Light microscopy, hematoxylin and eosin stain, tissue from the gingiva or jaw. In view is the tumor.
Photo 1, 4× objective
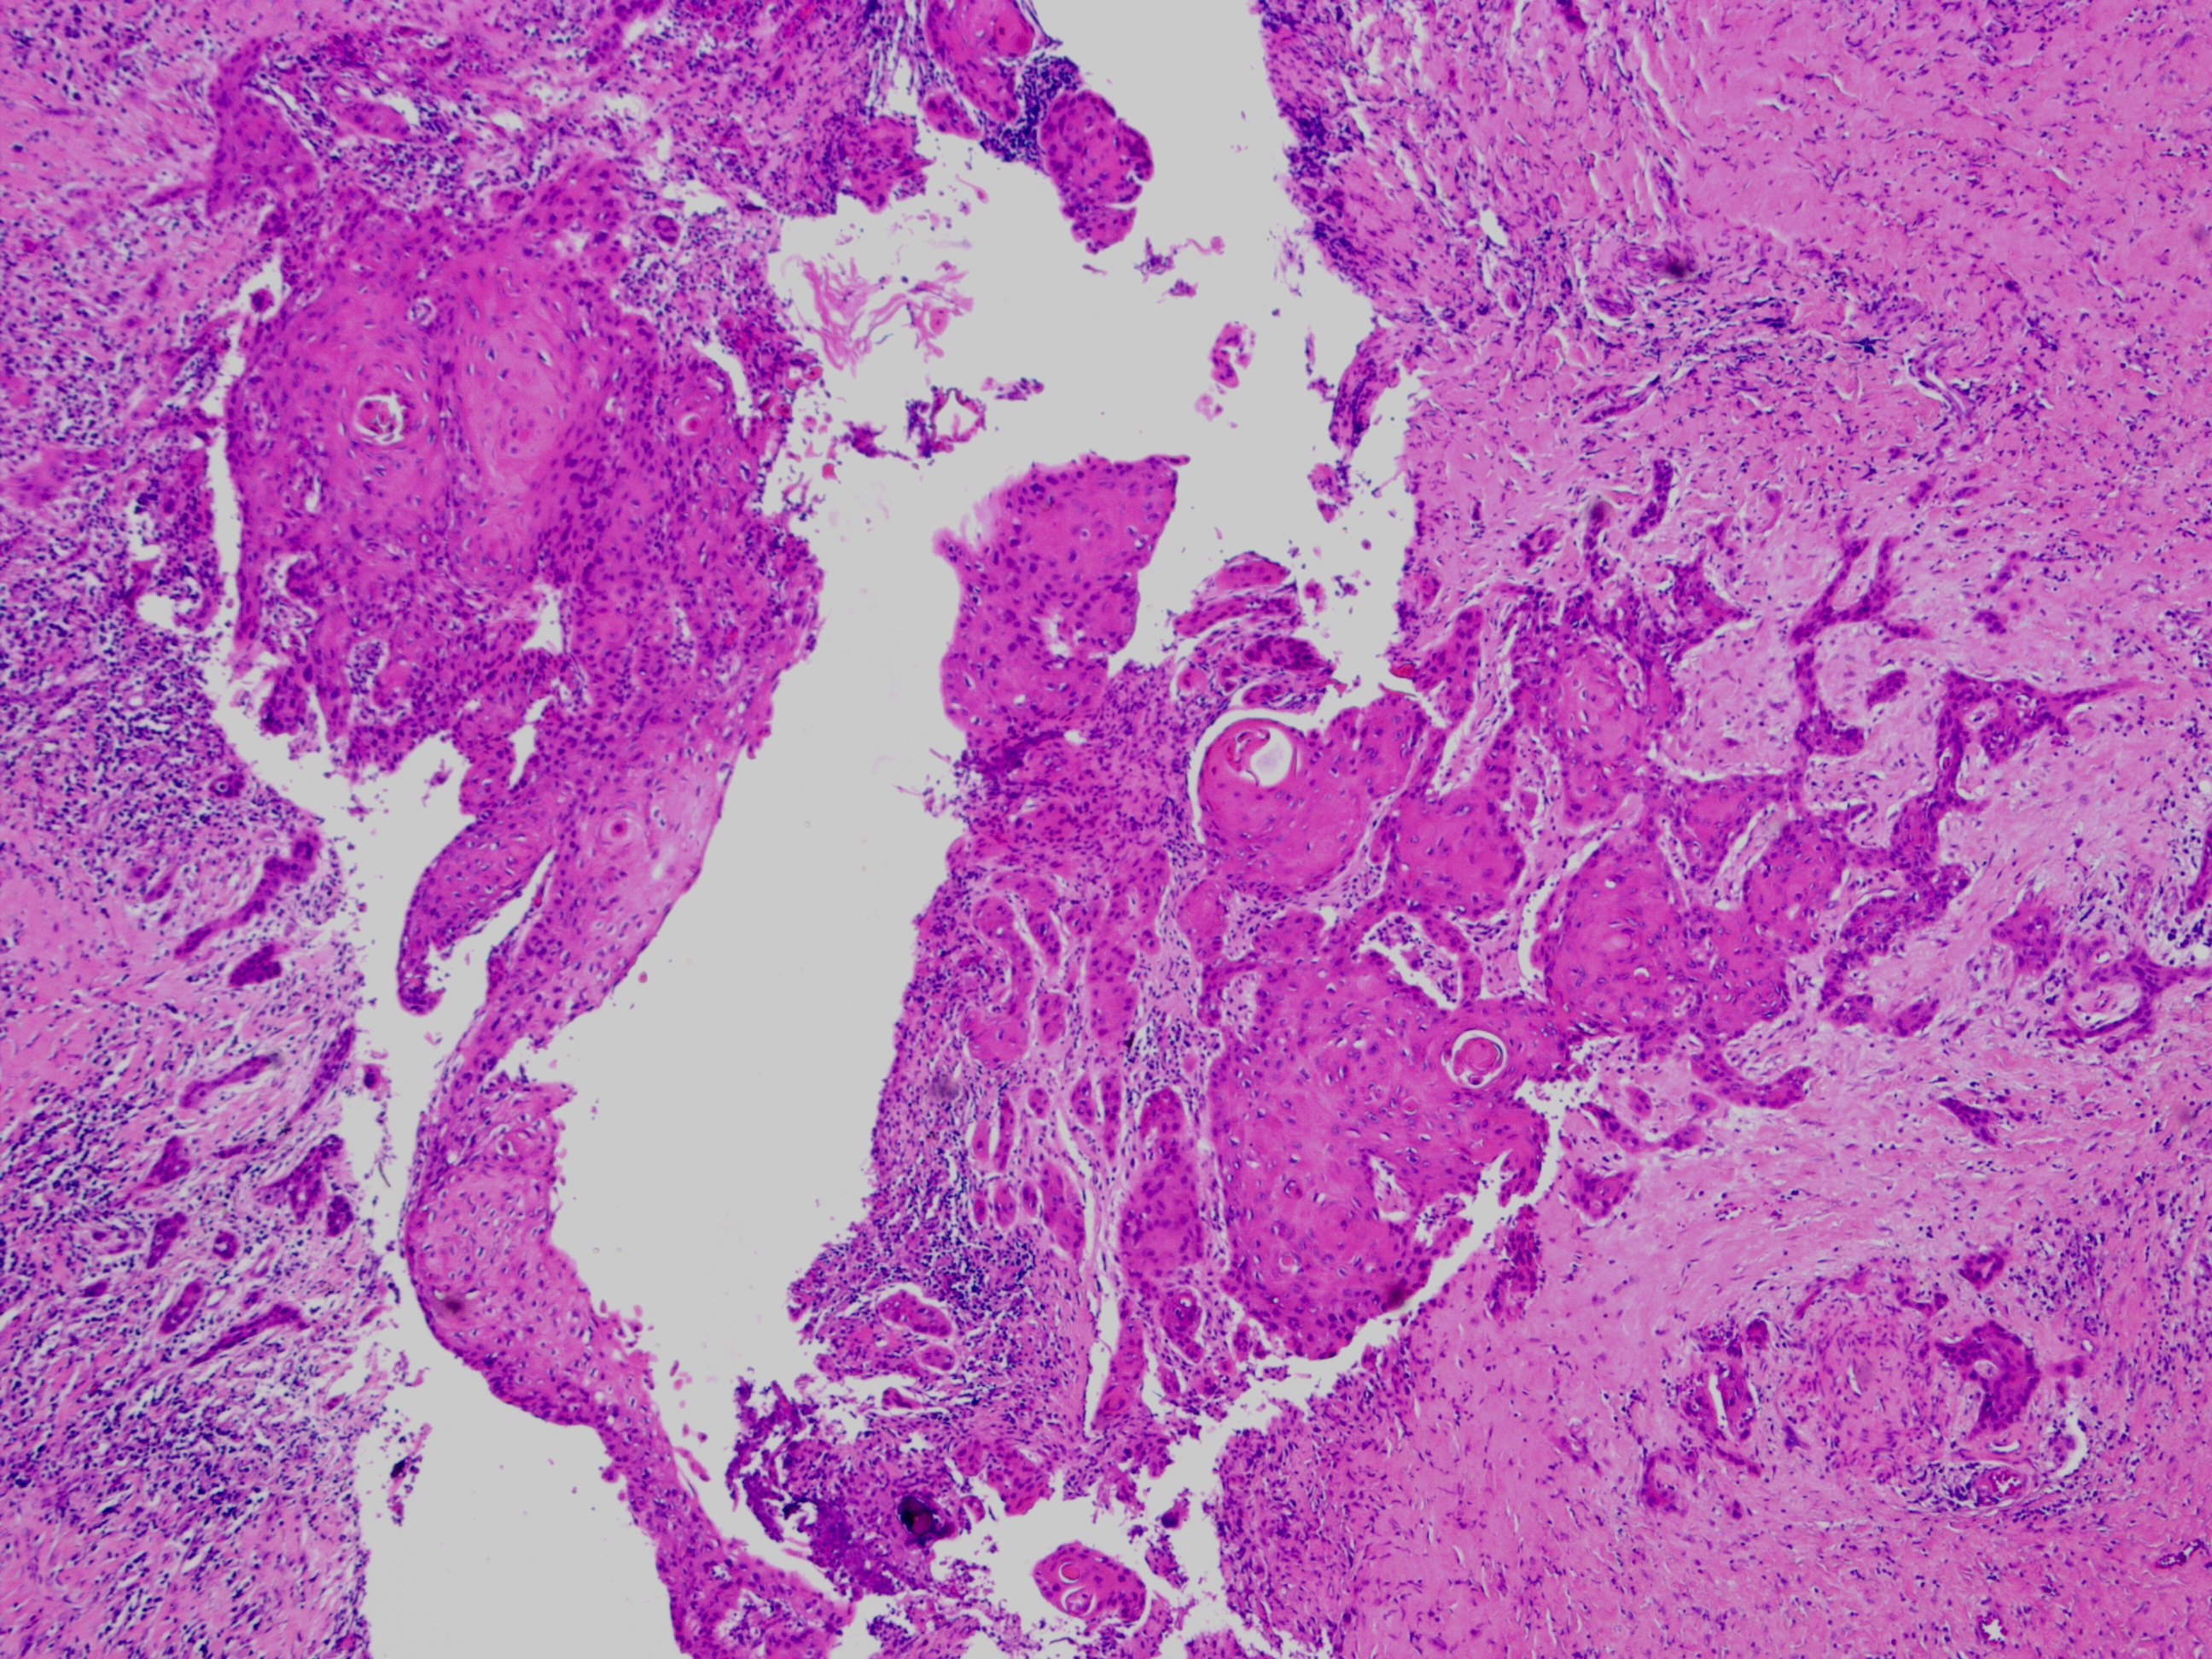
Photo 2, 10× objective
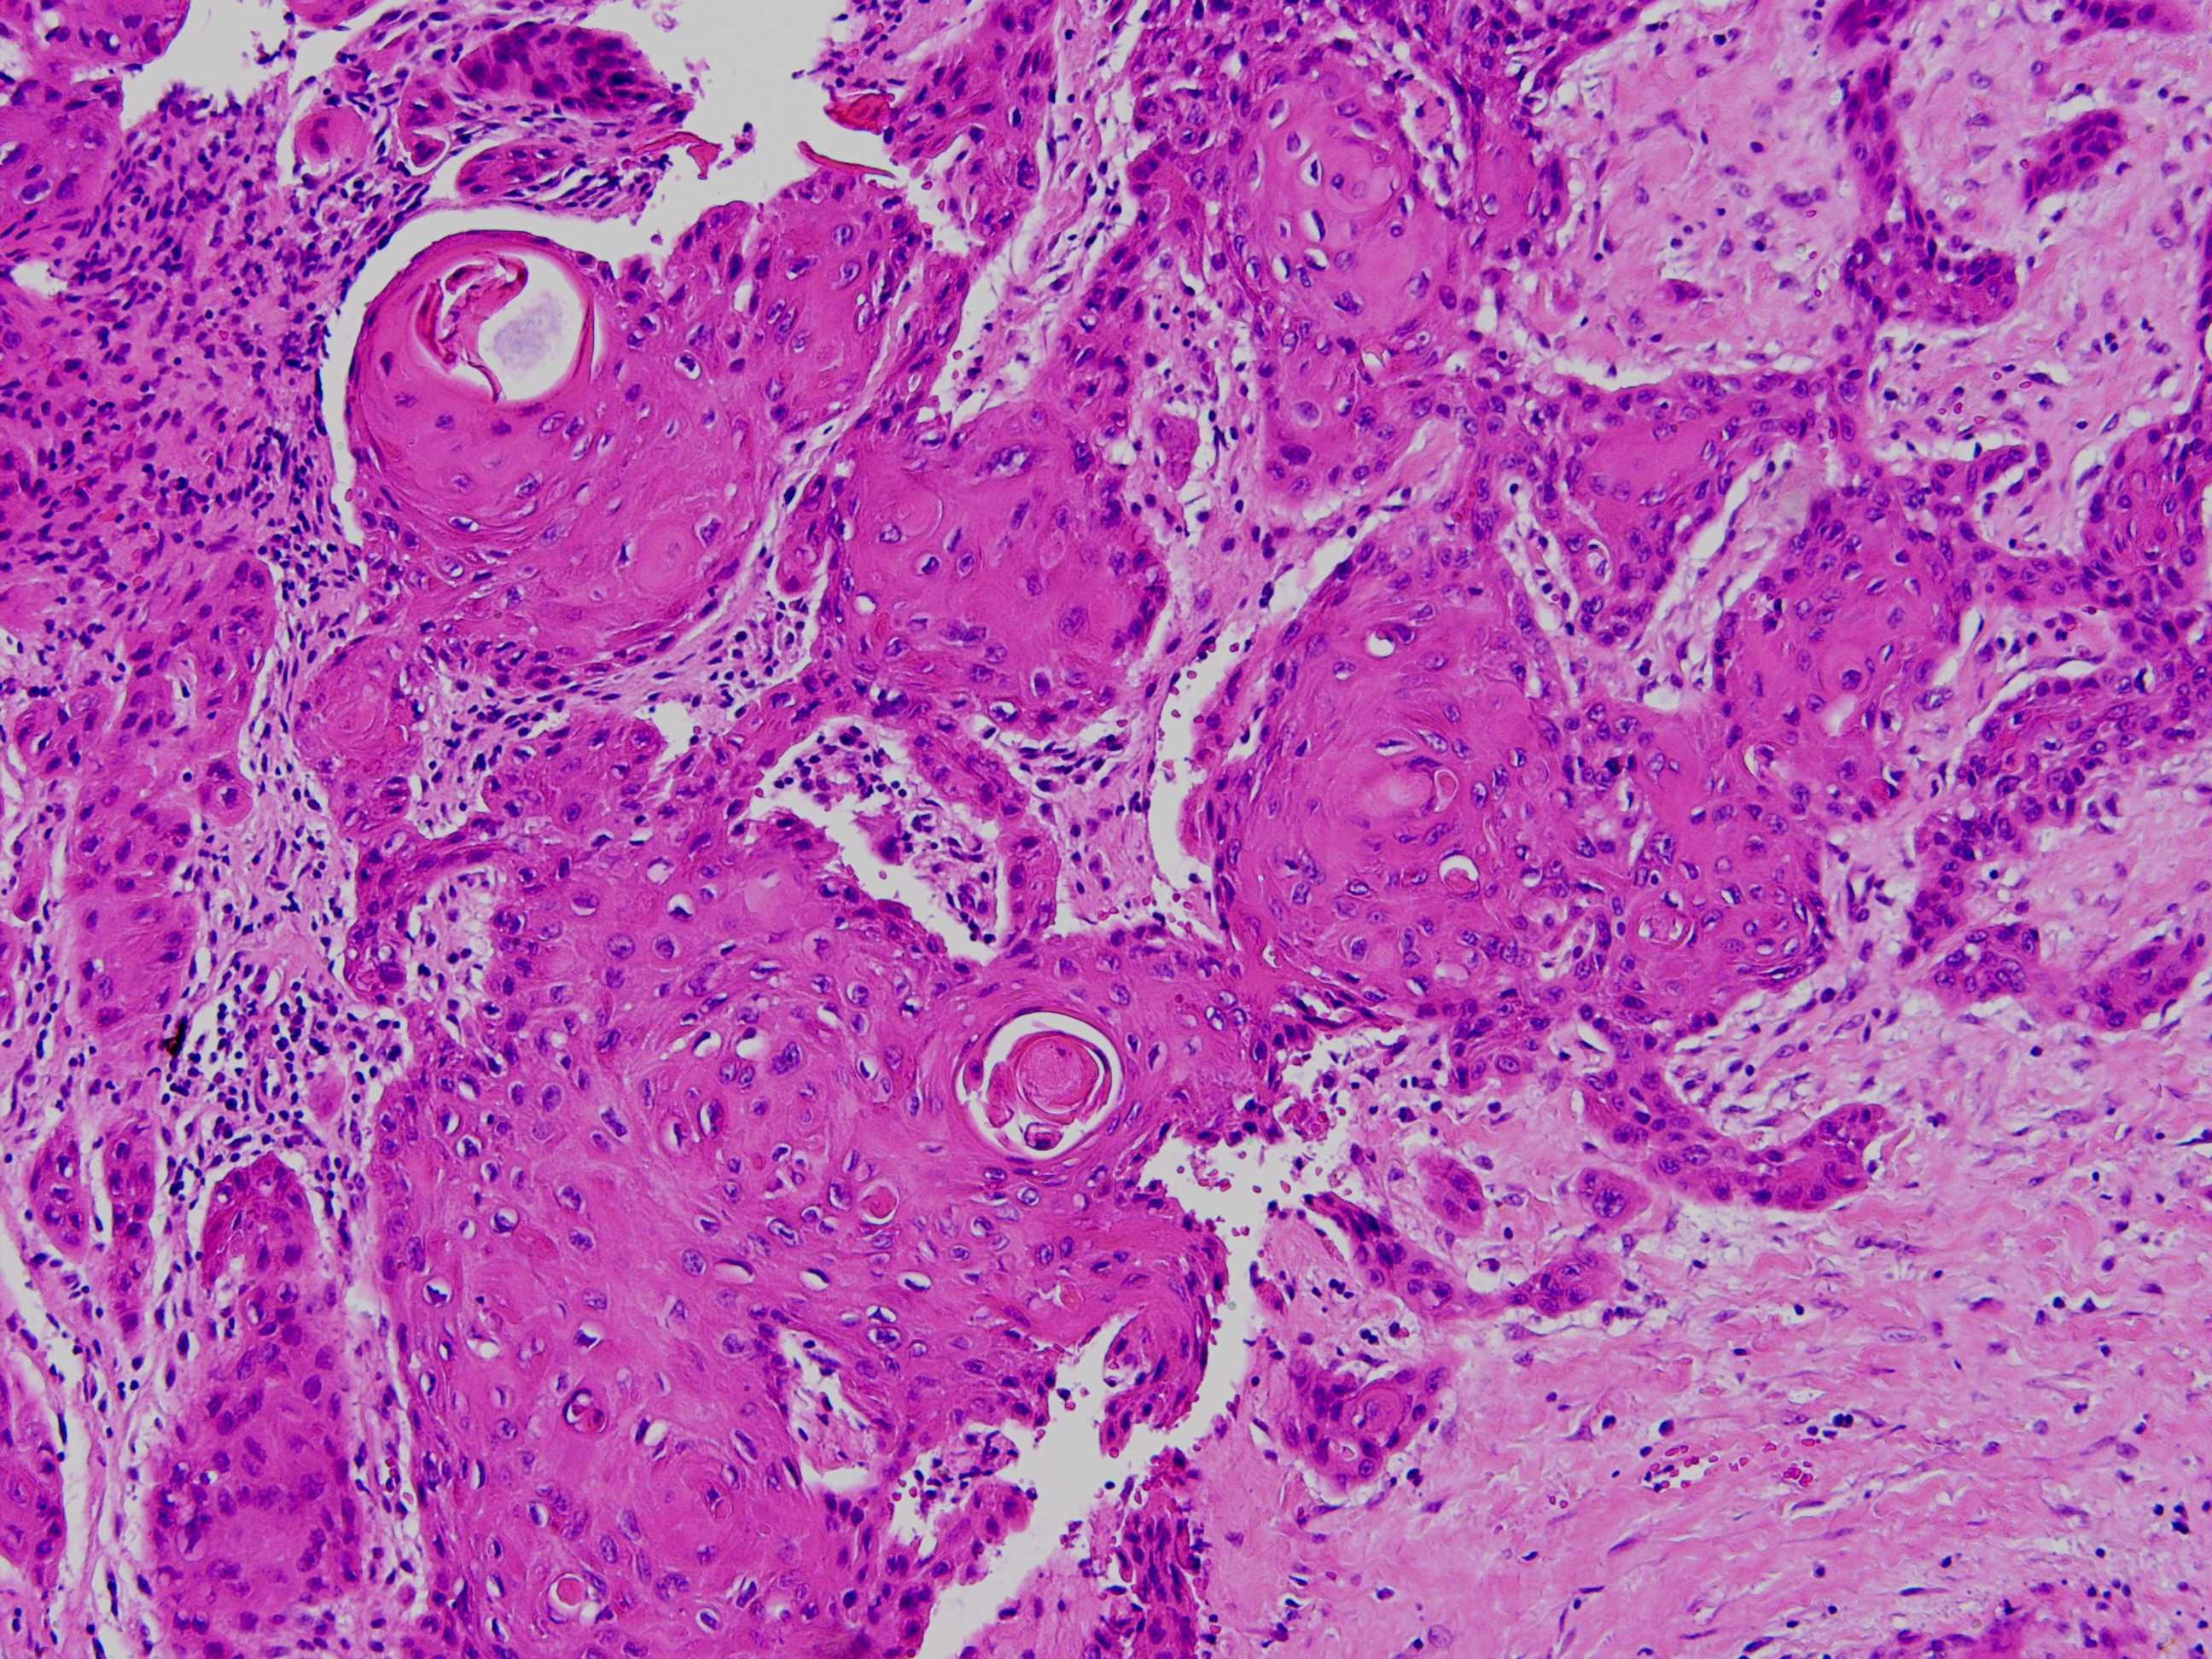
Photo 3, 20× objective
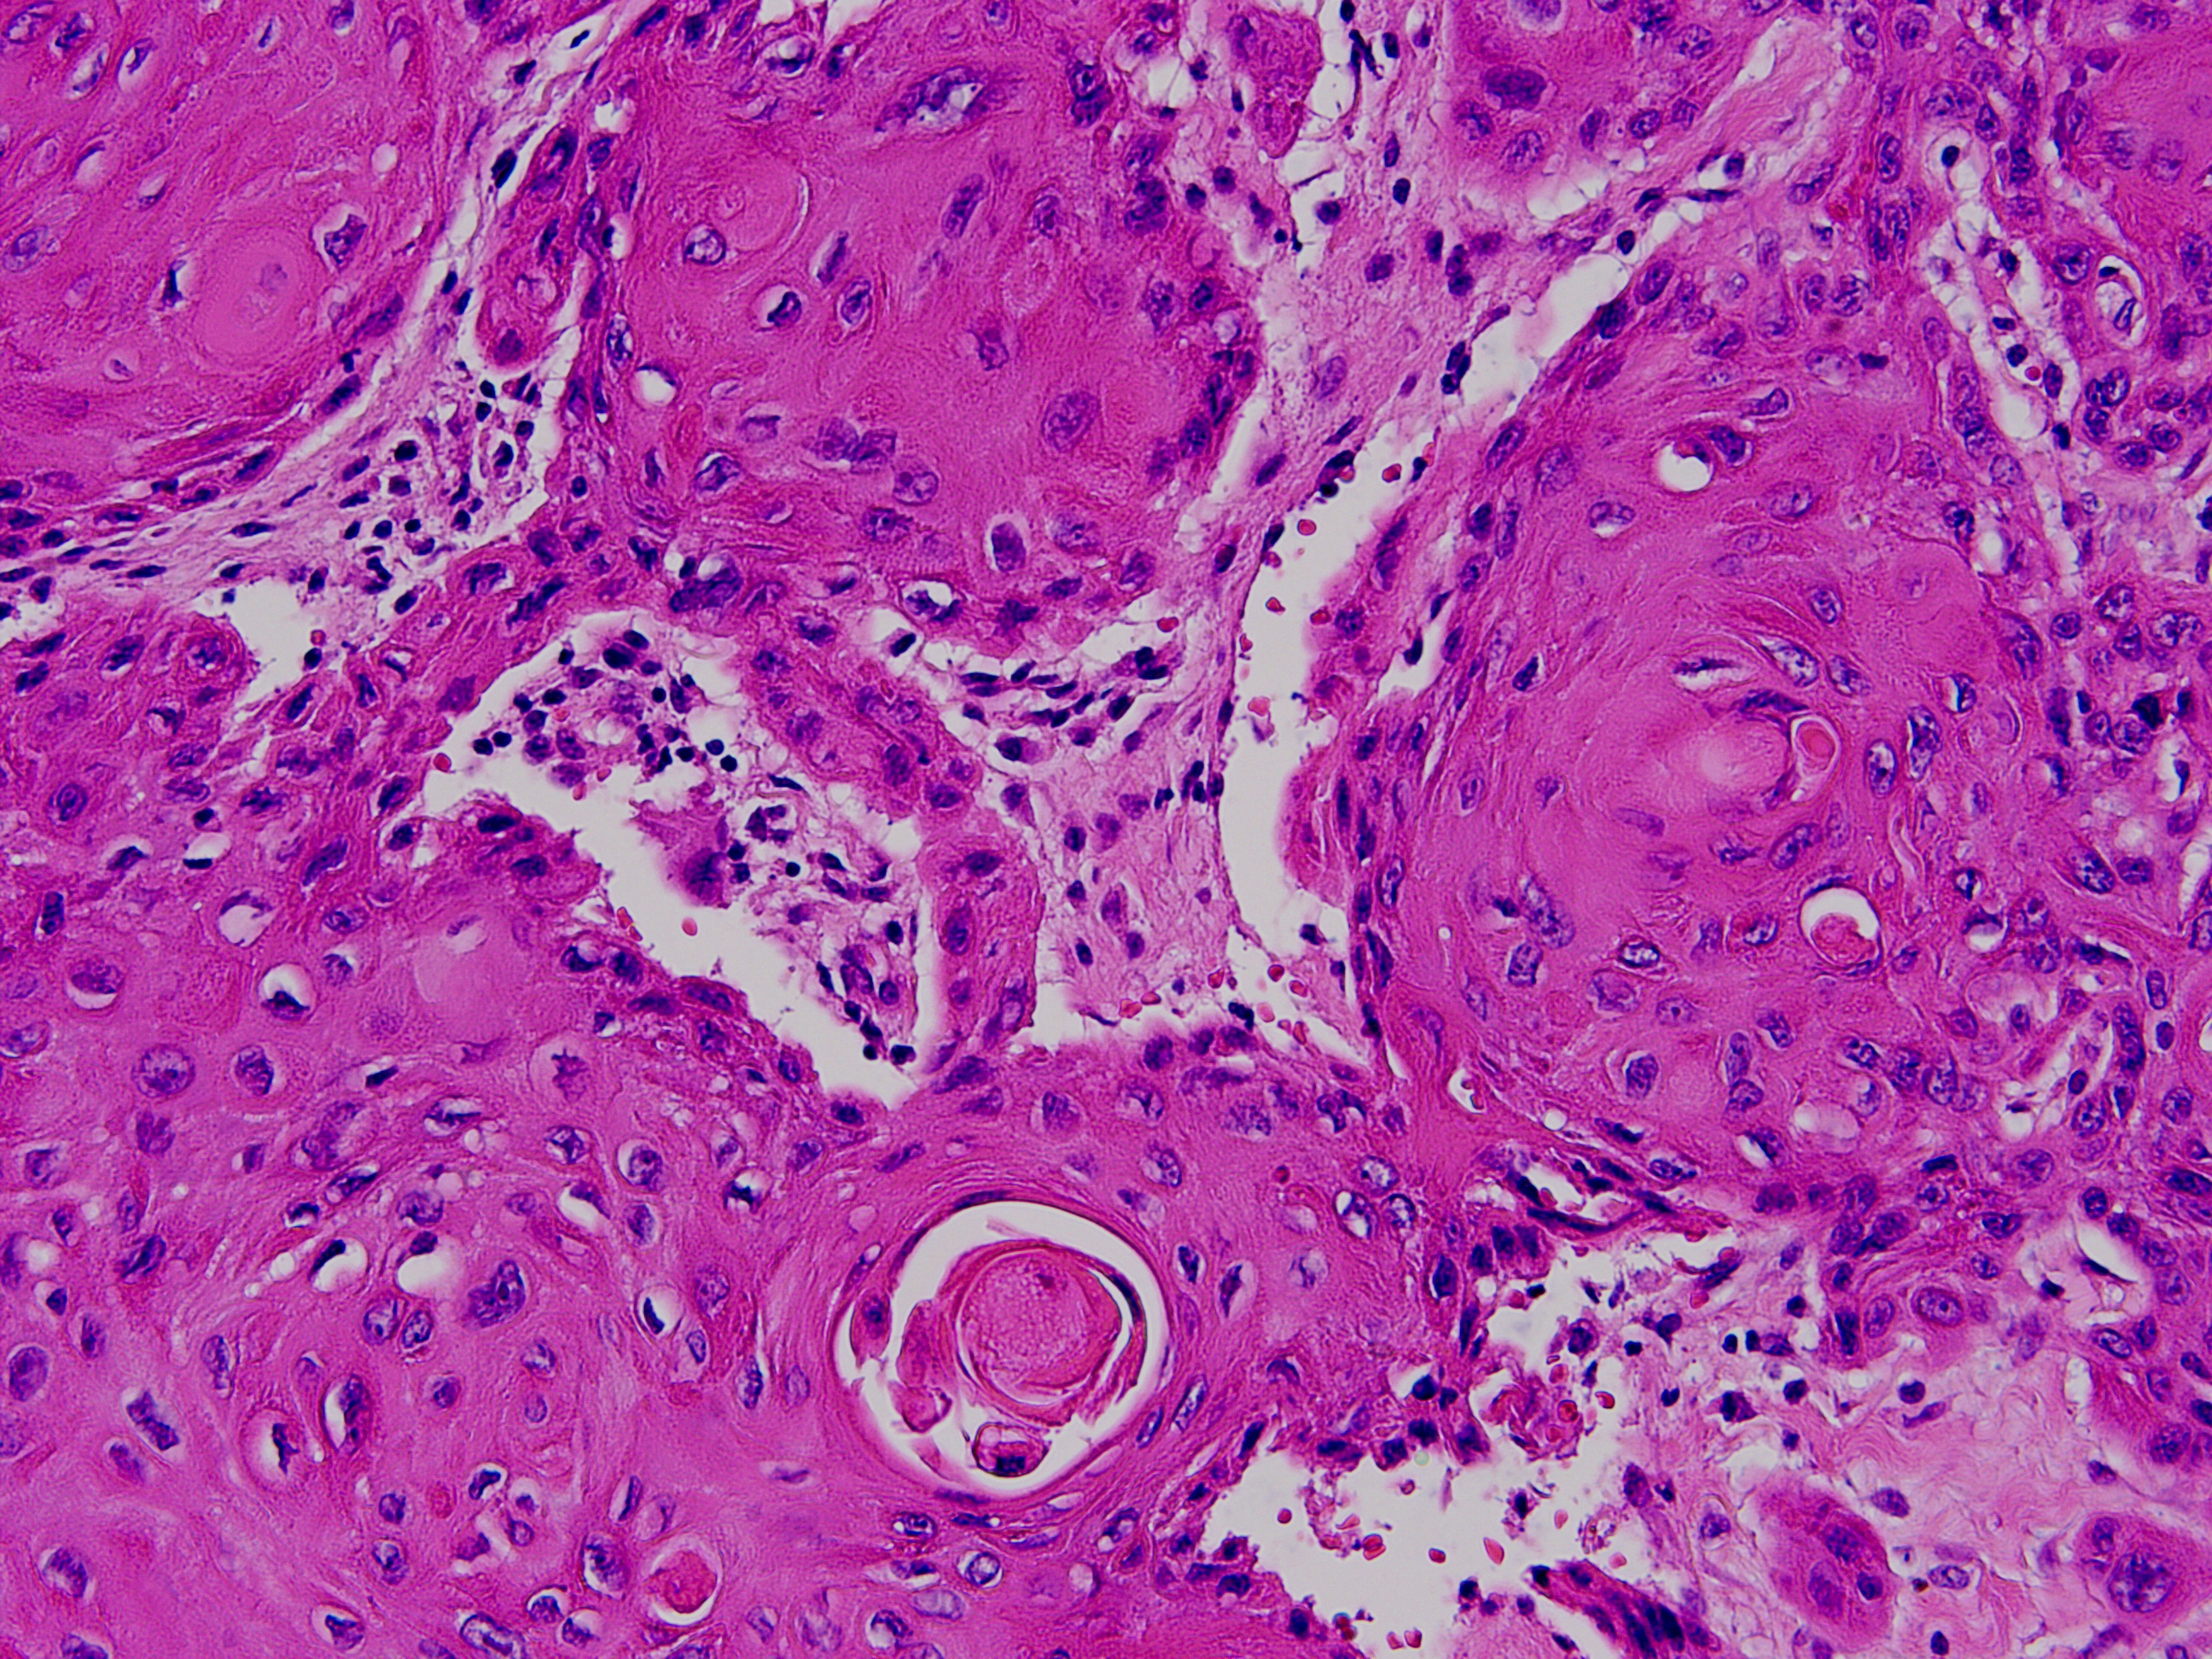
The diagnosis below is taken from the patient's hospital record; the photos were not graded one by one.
The diagnosis is well differentiated squamous cell carcinoma (G1).